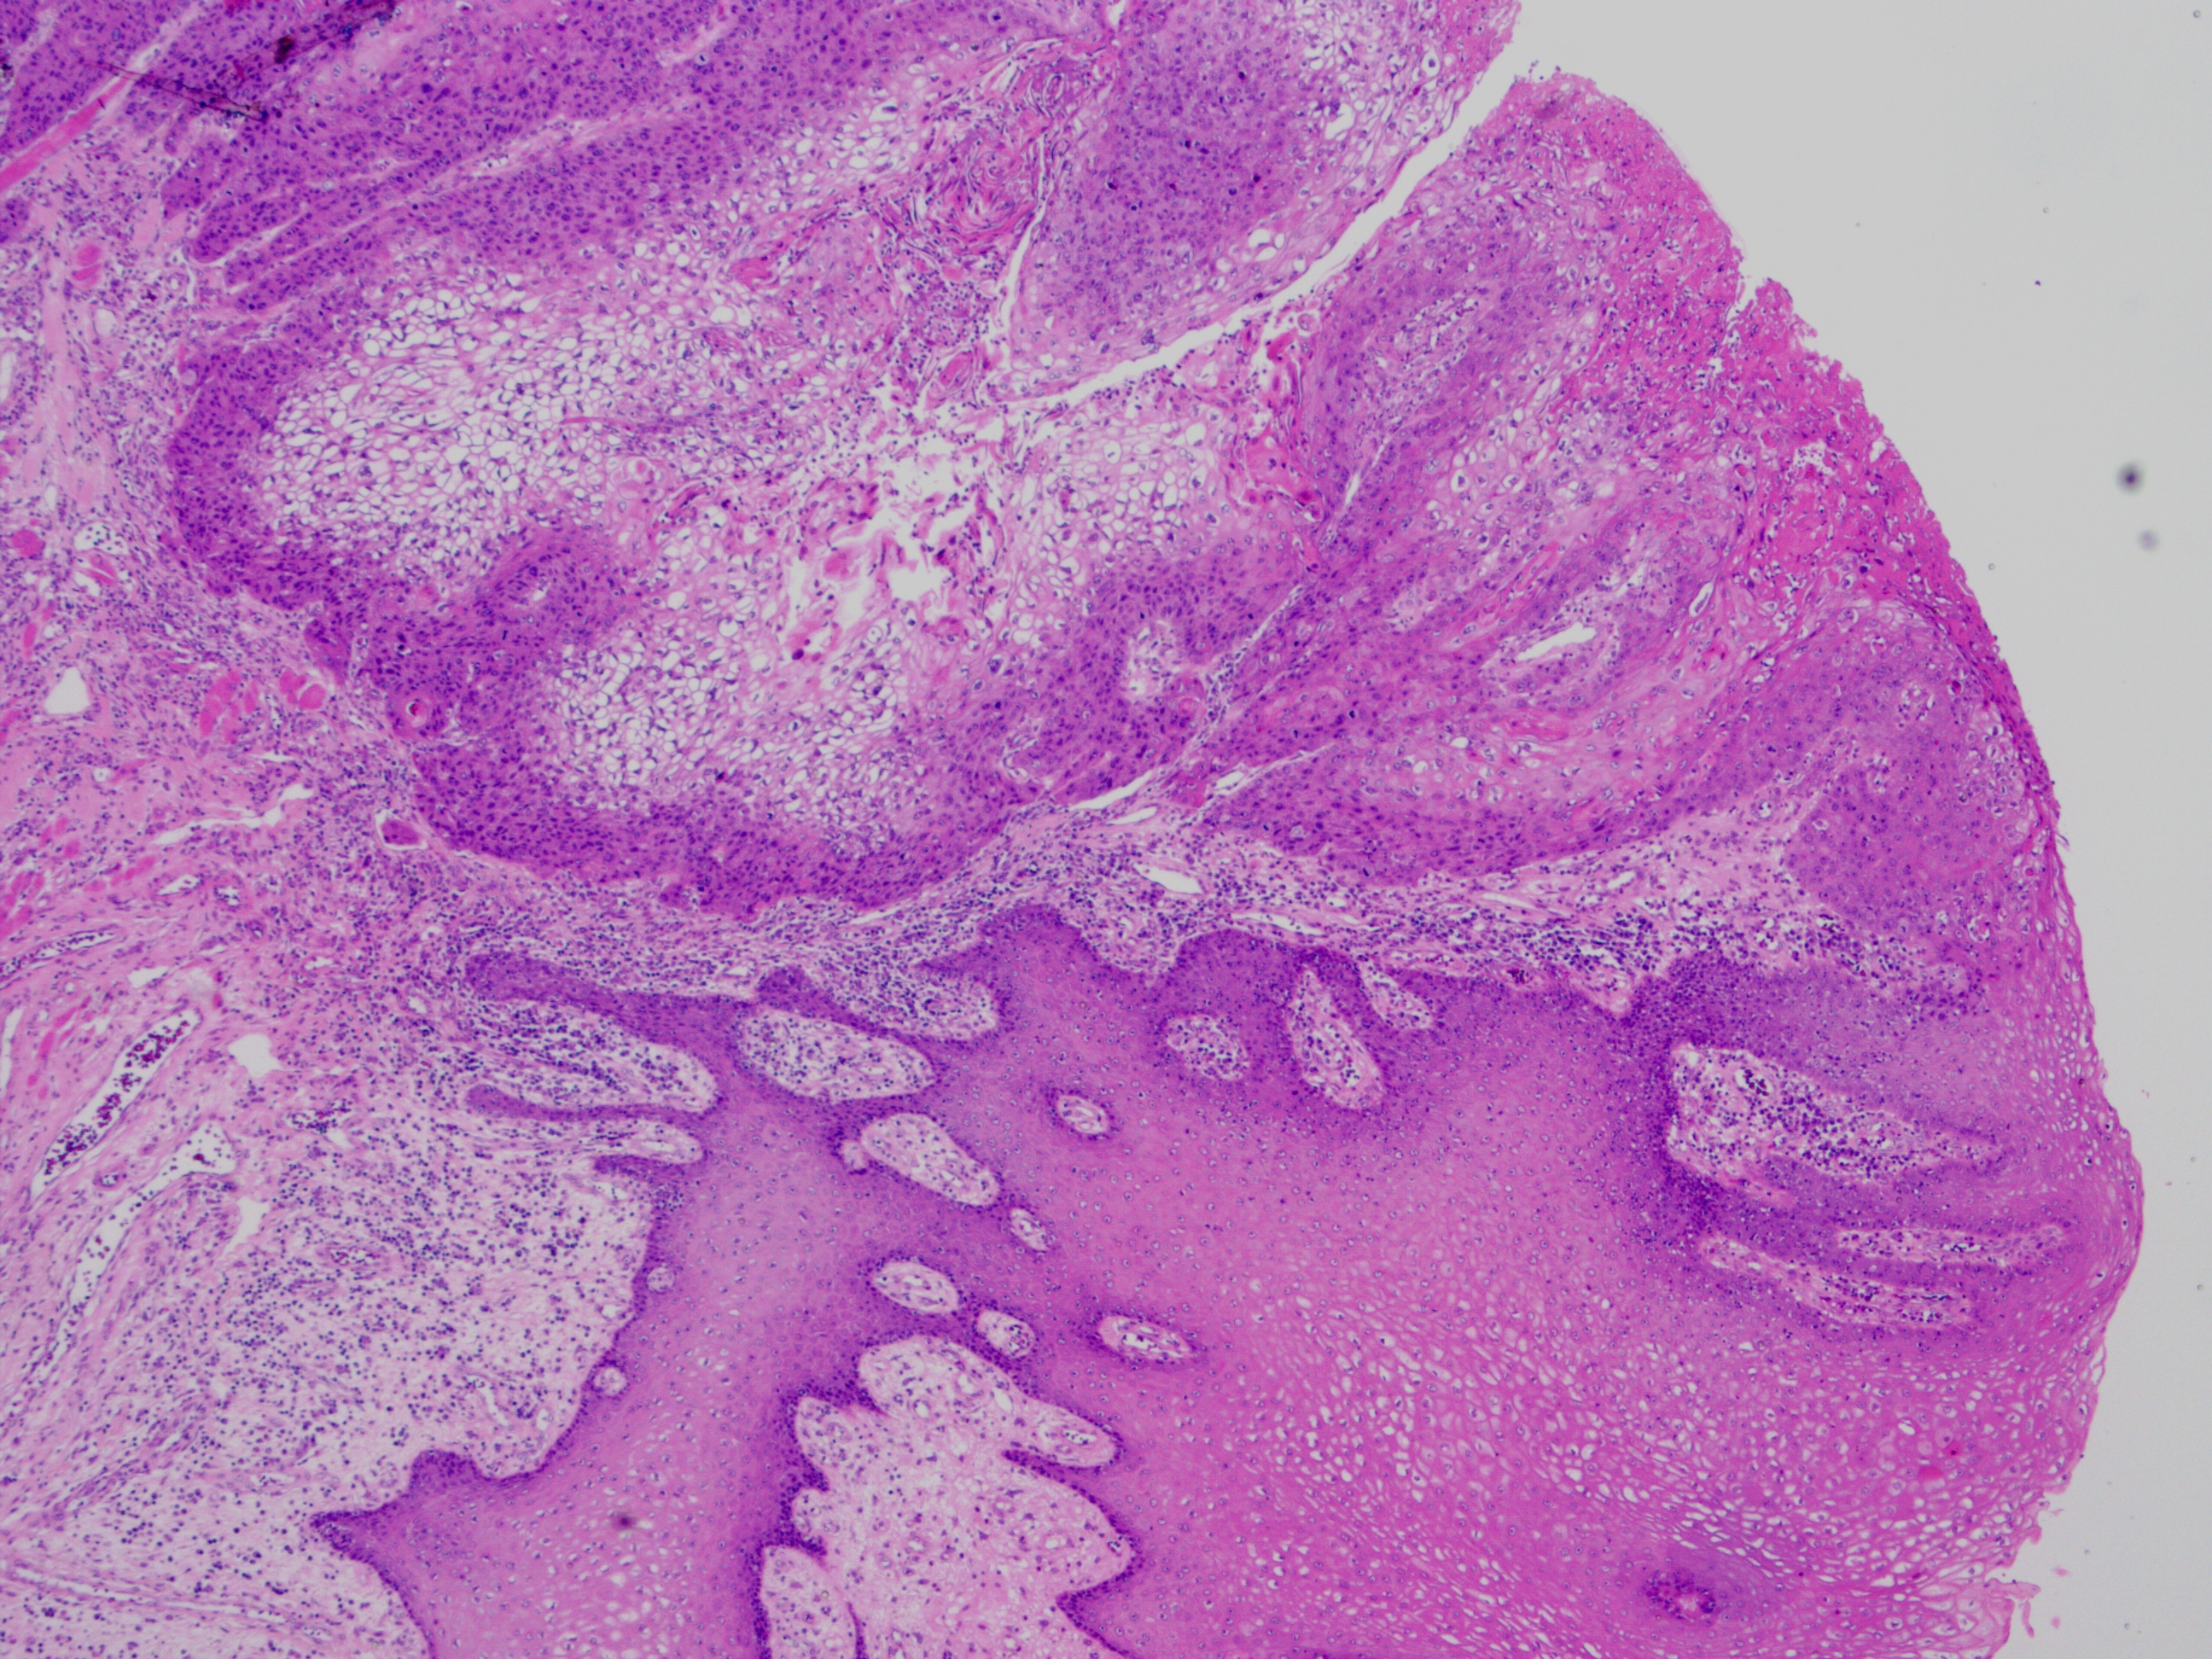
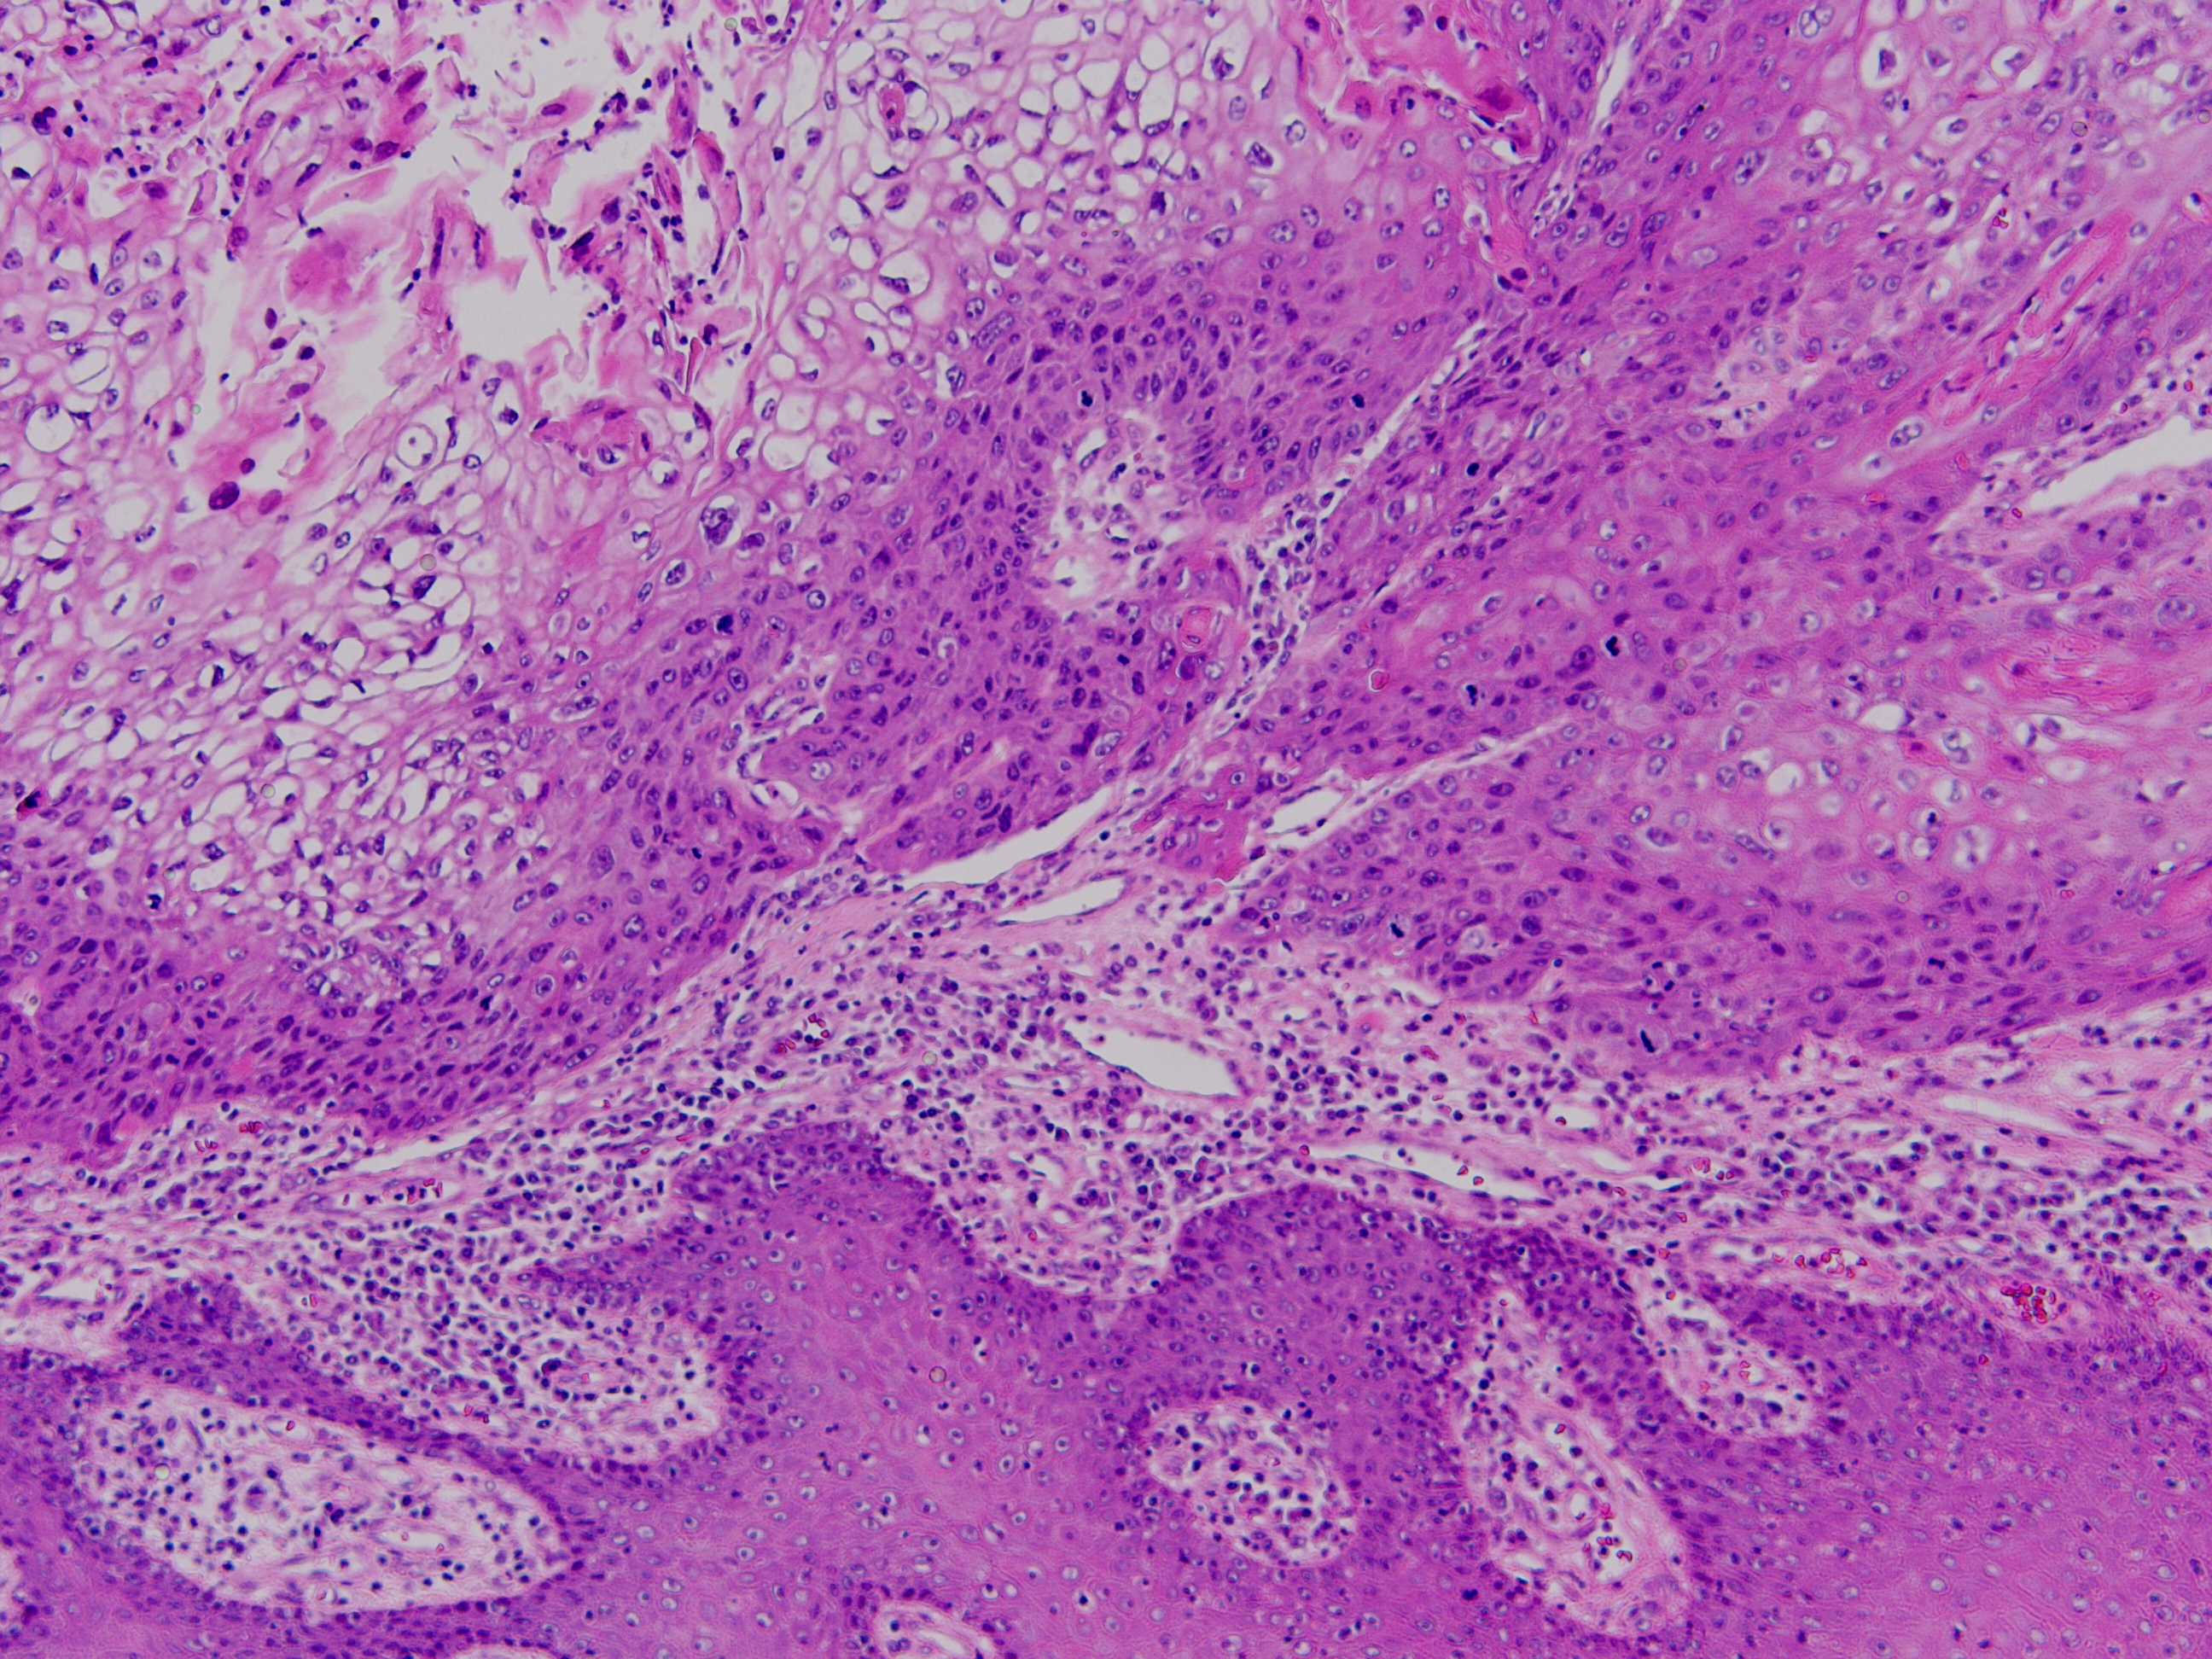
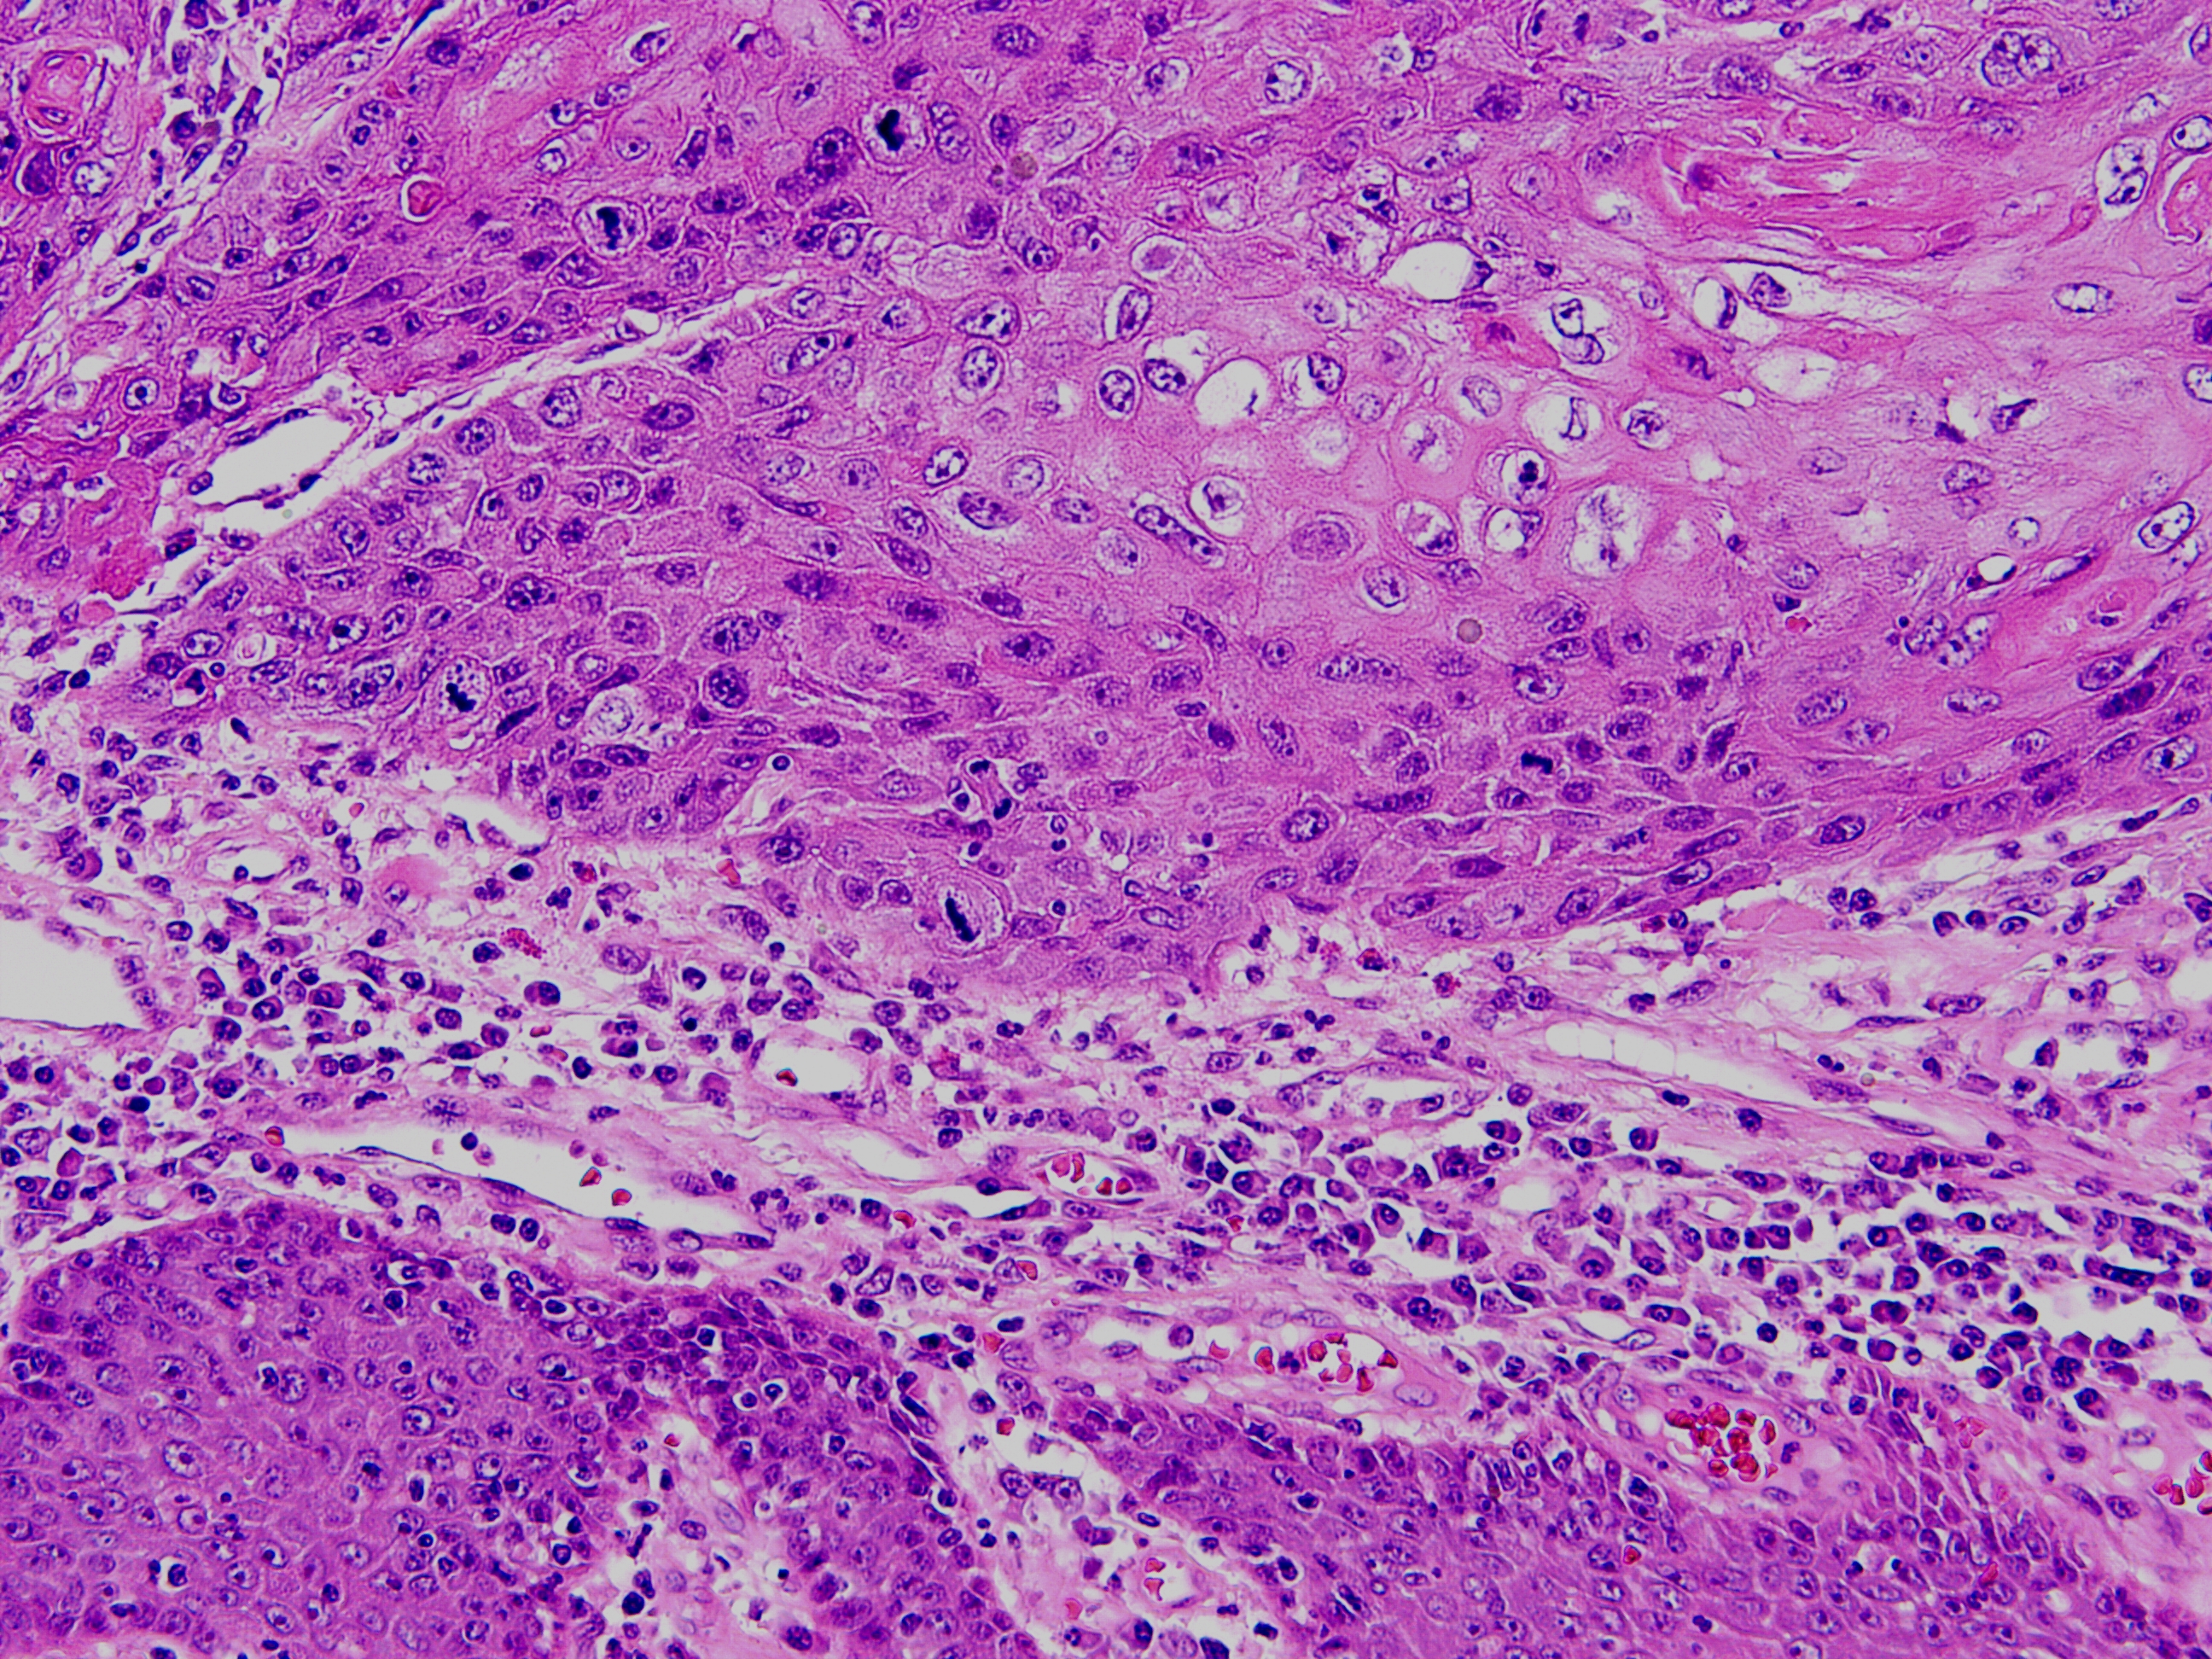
H&E-stained tissue from a patient who had surgery for a lesion of the tongue. The photos show the tumor at ×40, ×100 and ×200, in that order.
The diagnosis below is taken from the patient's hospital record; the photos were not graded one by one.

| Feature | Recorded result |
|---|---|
| Diagnosis | squamous cell carcinoma |
| Tumor differentiation | moderately differentiated |